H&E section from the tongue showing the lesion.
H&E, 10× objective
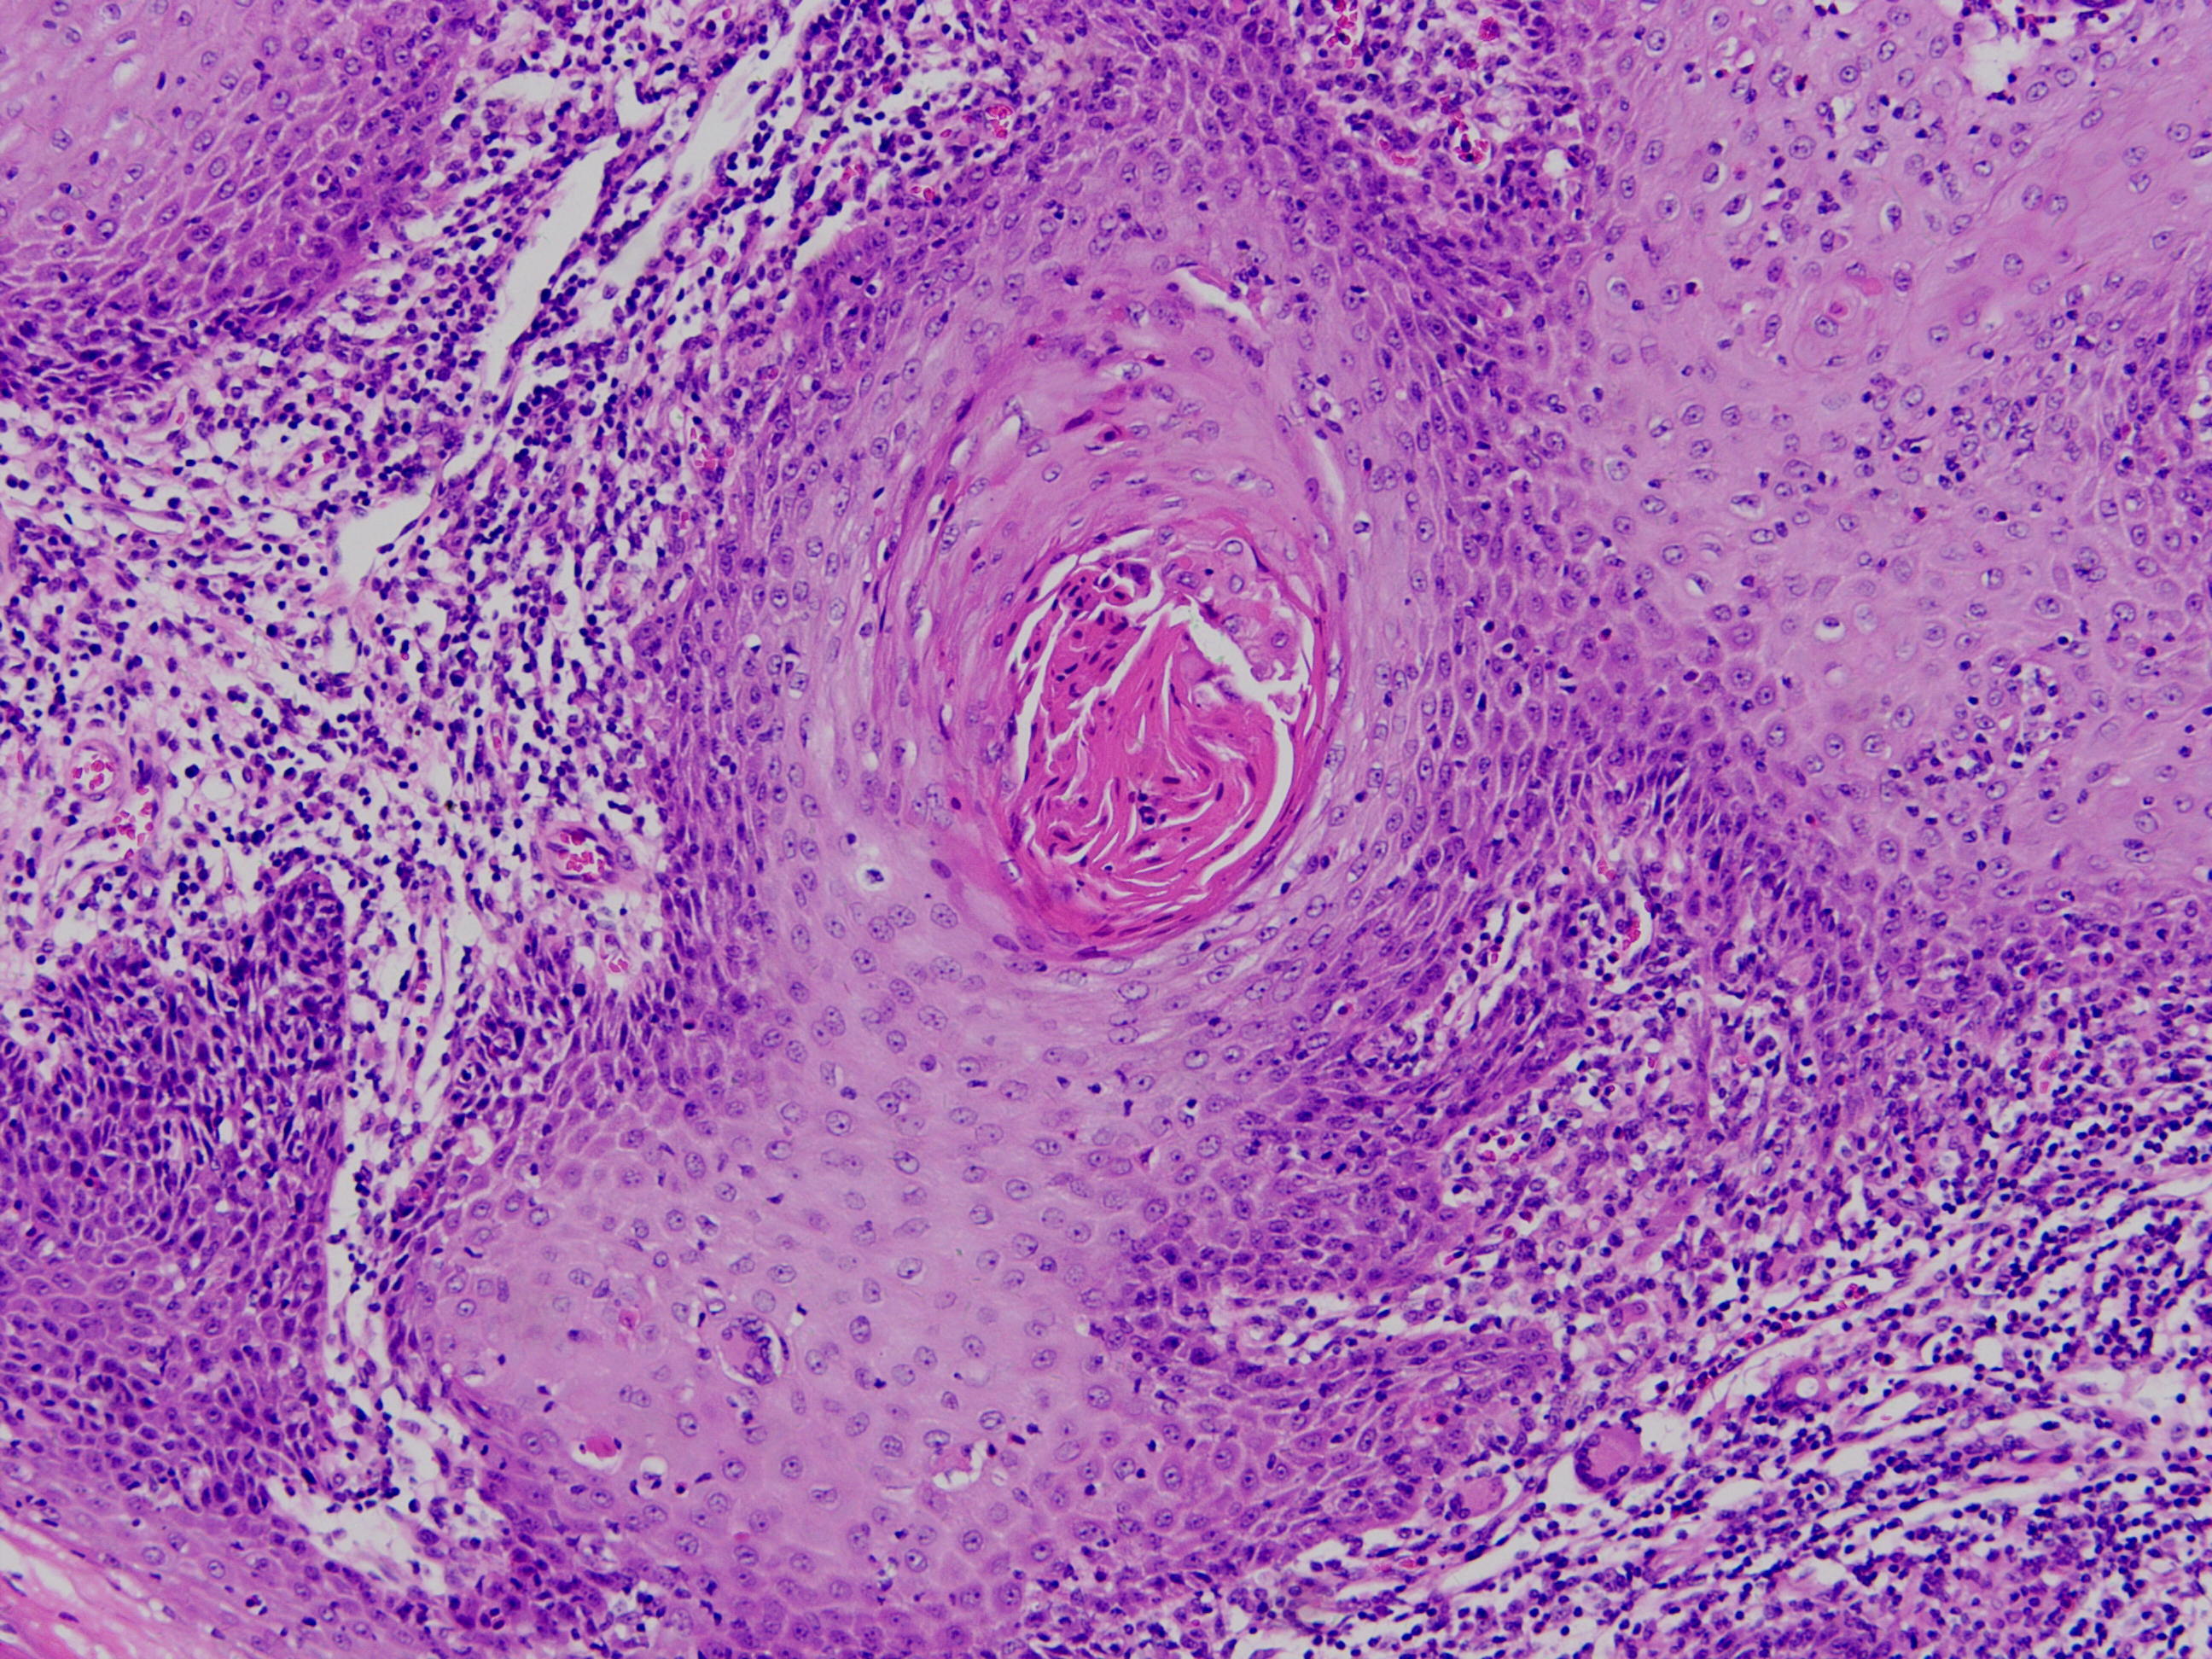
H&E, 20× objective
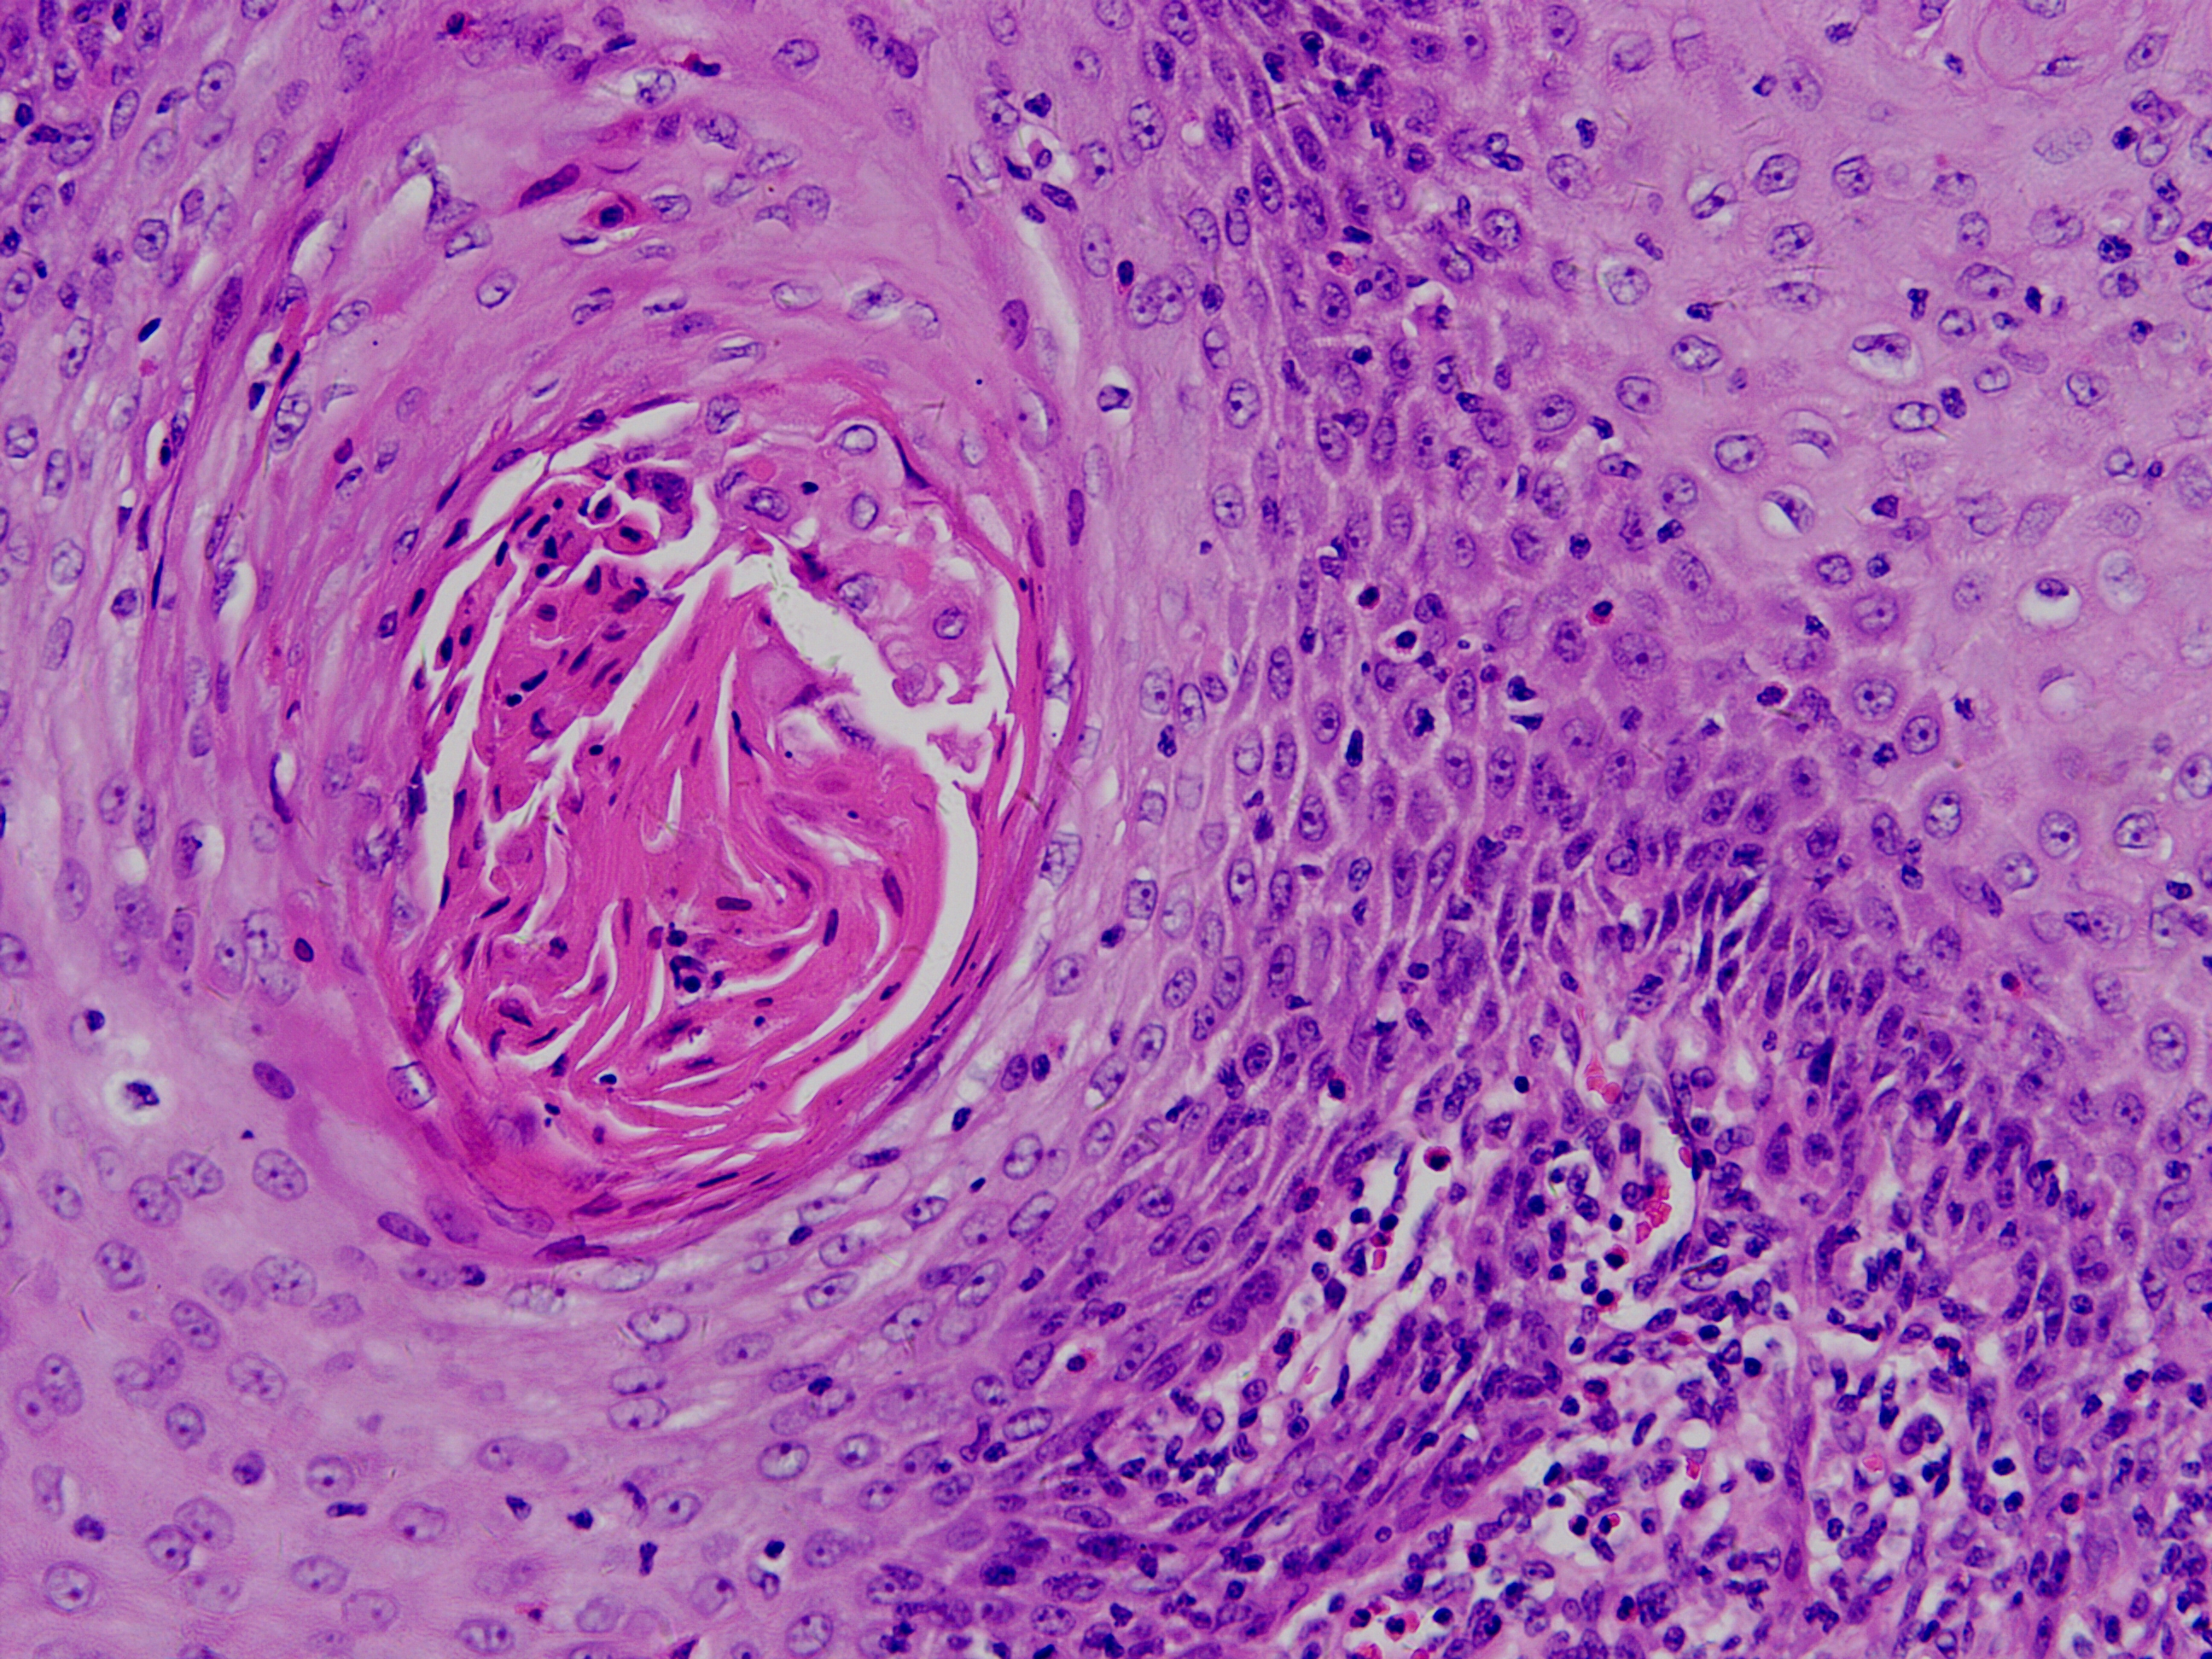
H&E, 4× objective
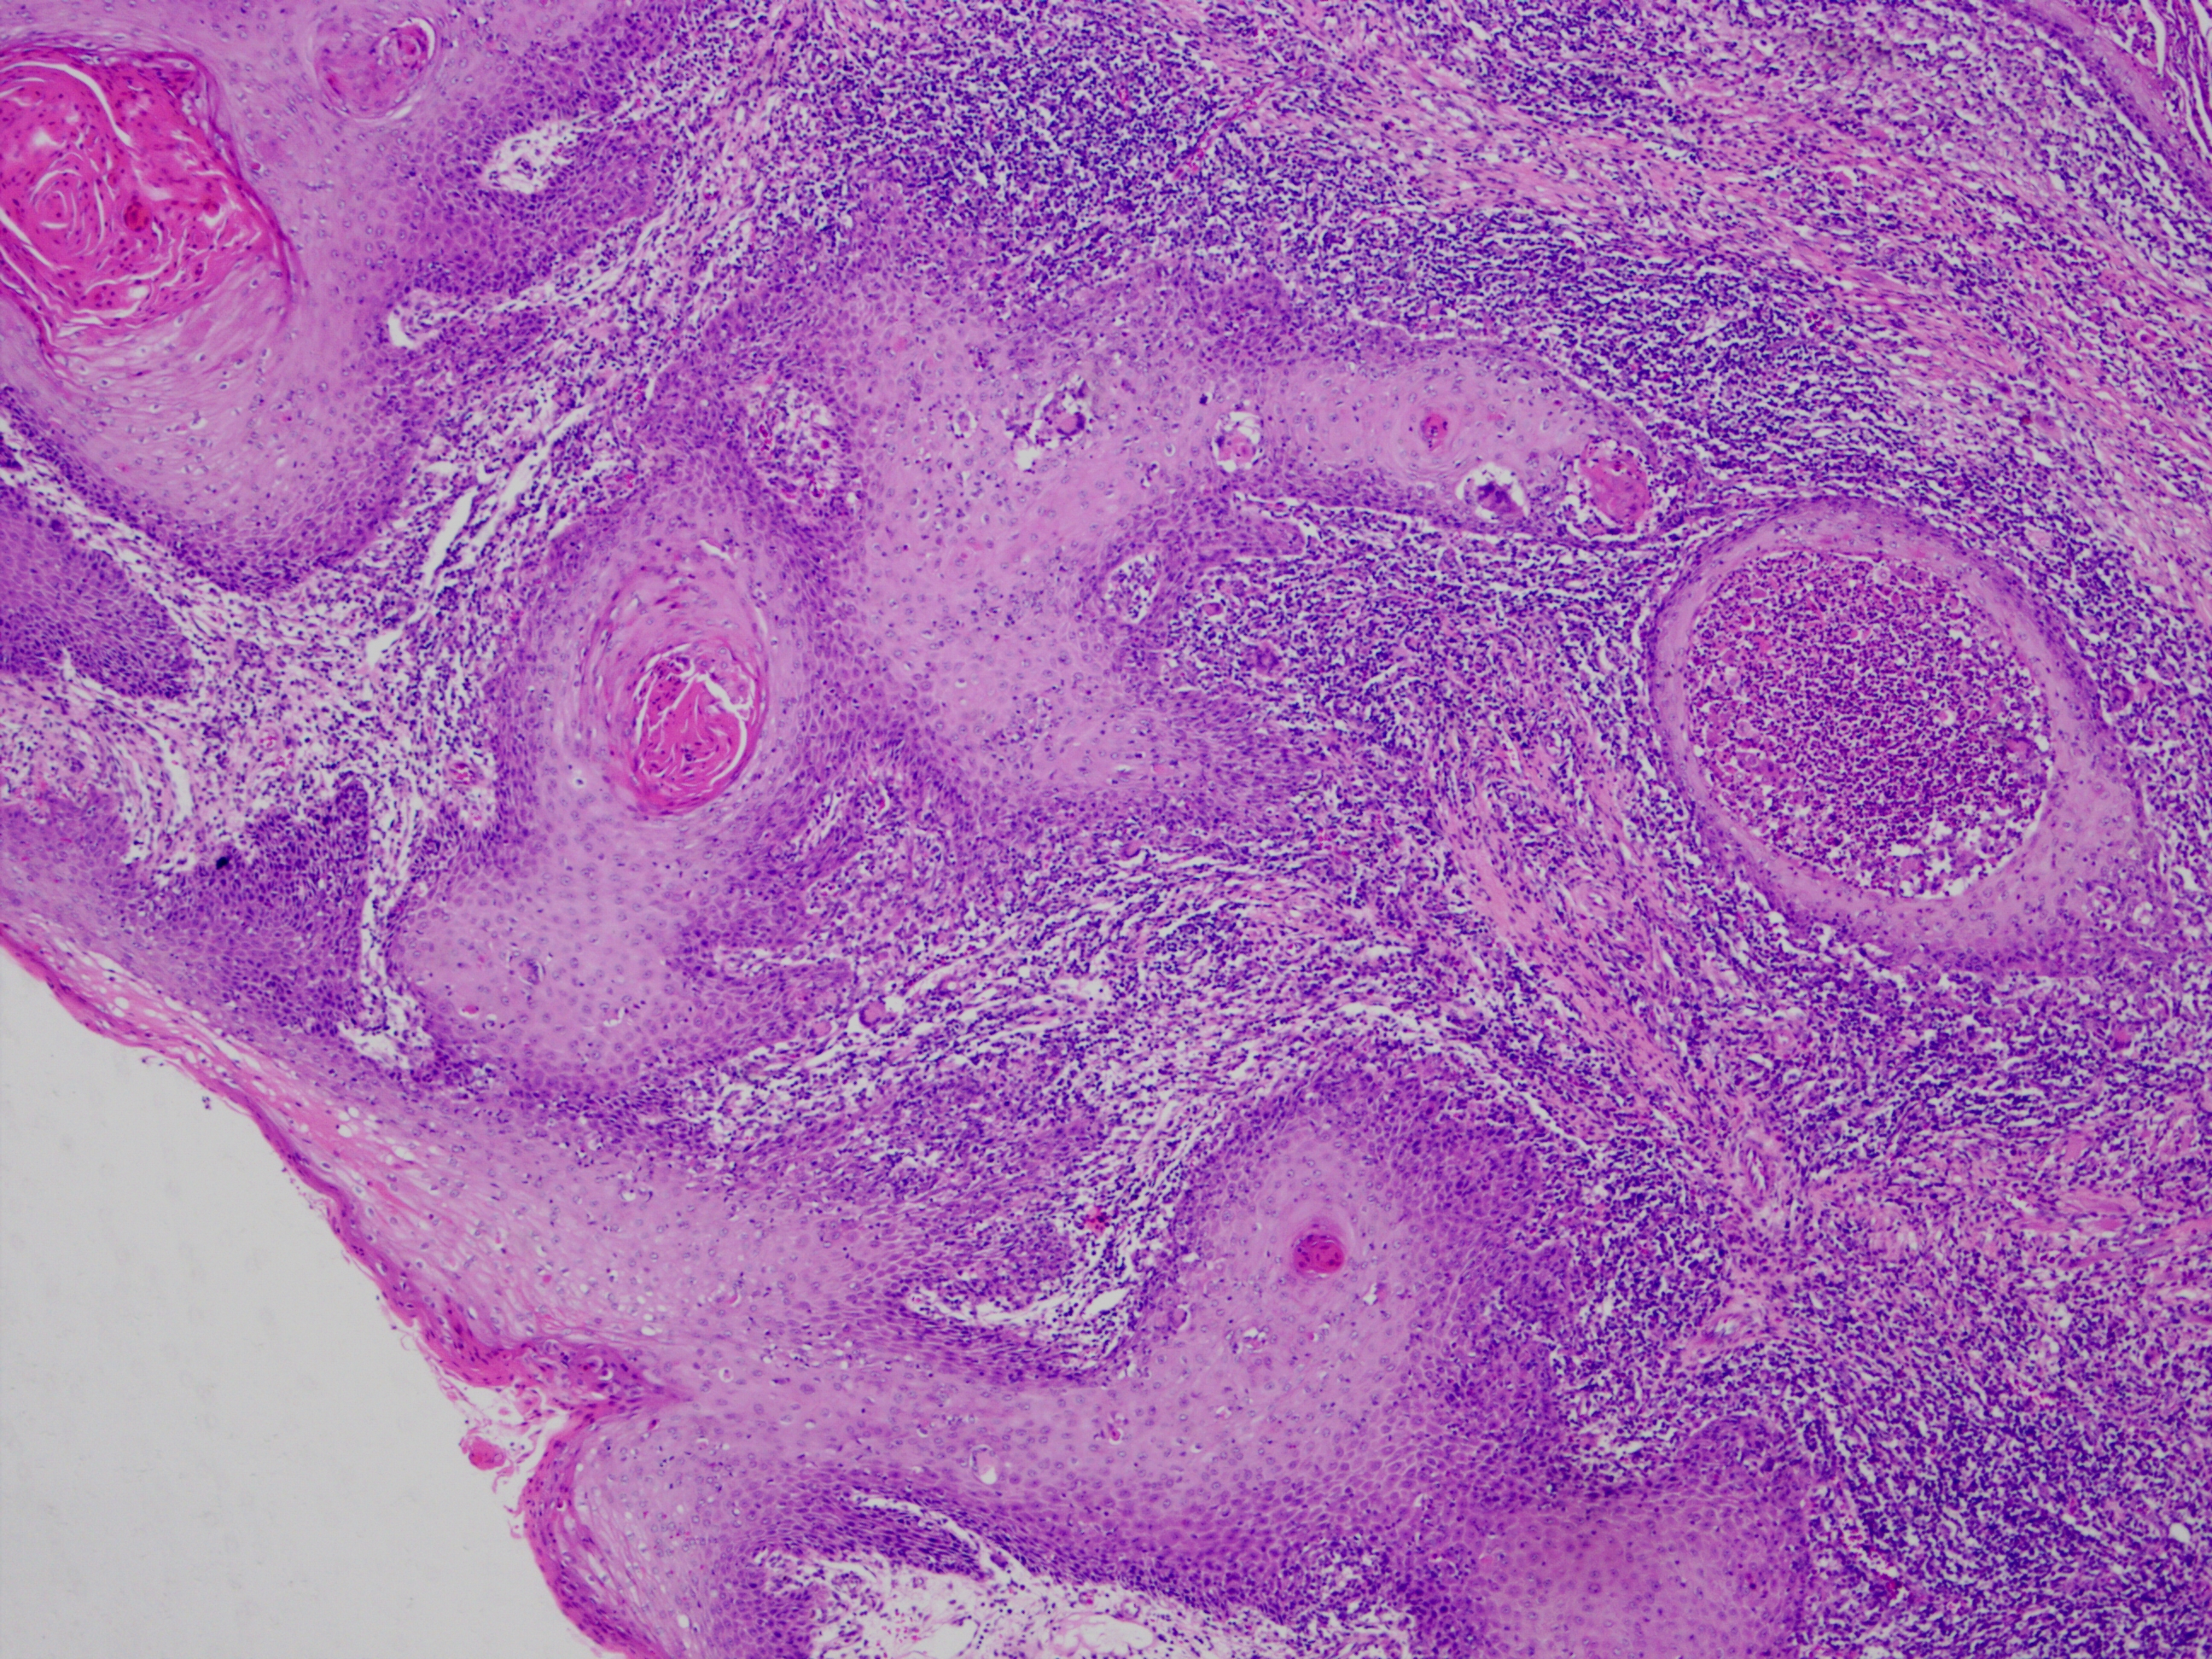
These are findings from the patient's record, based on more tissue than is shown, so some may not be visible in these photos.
The recorded diagnosis is squamous cell carcinoma (SCC), well differentiated. The record does not list vascular invasion, perineural invasion or metastasis to head and neck lymph nodes. The resection margin was recorded as clear of tumor.